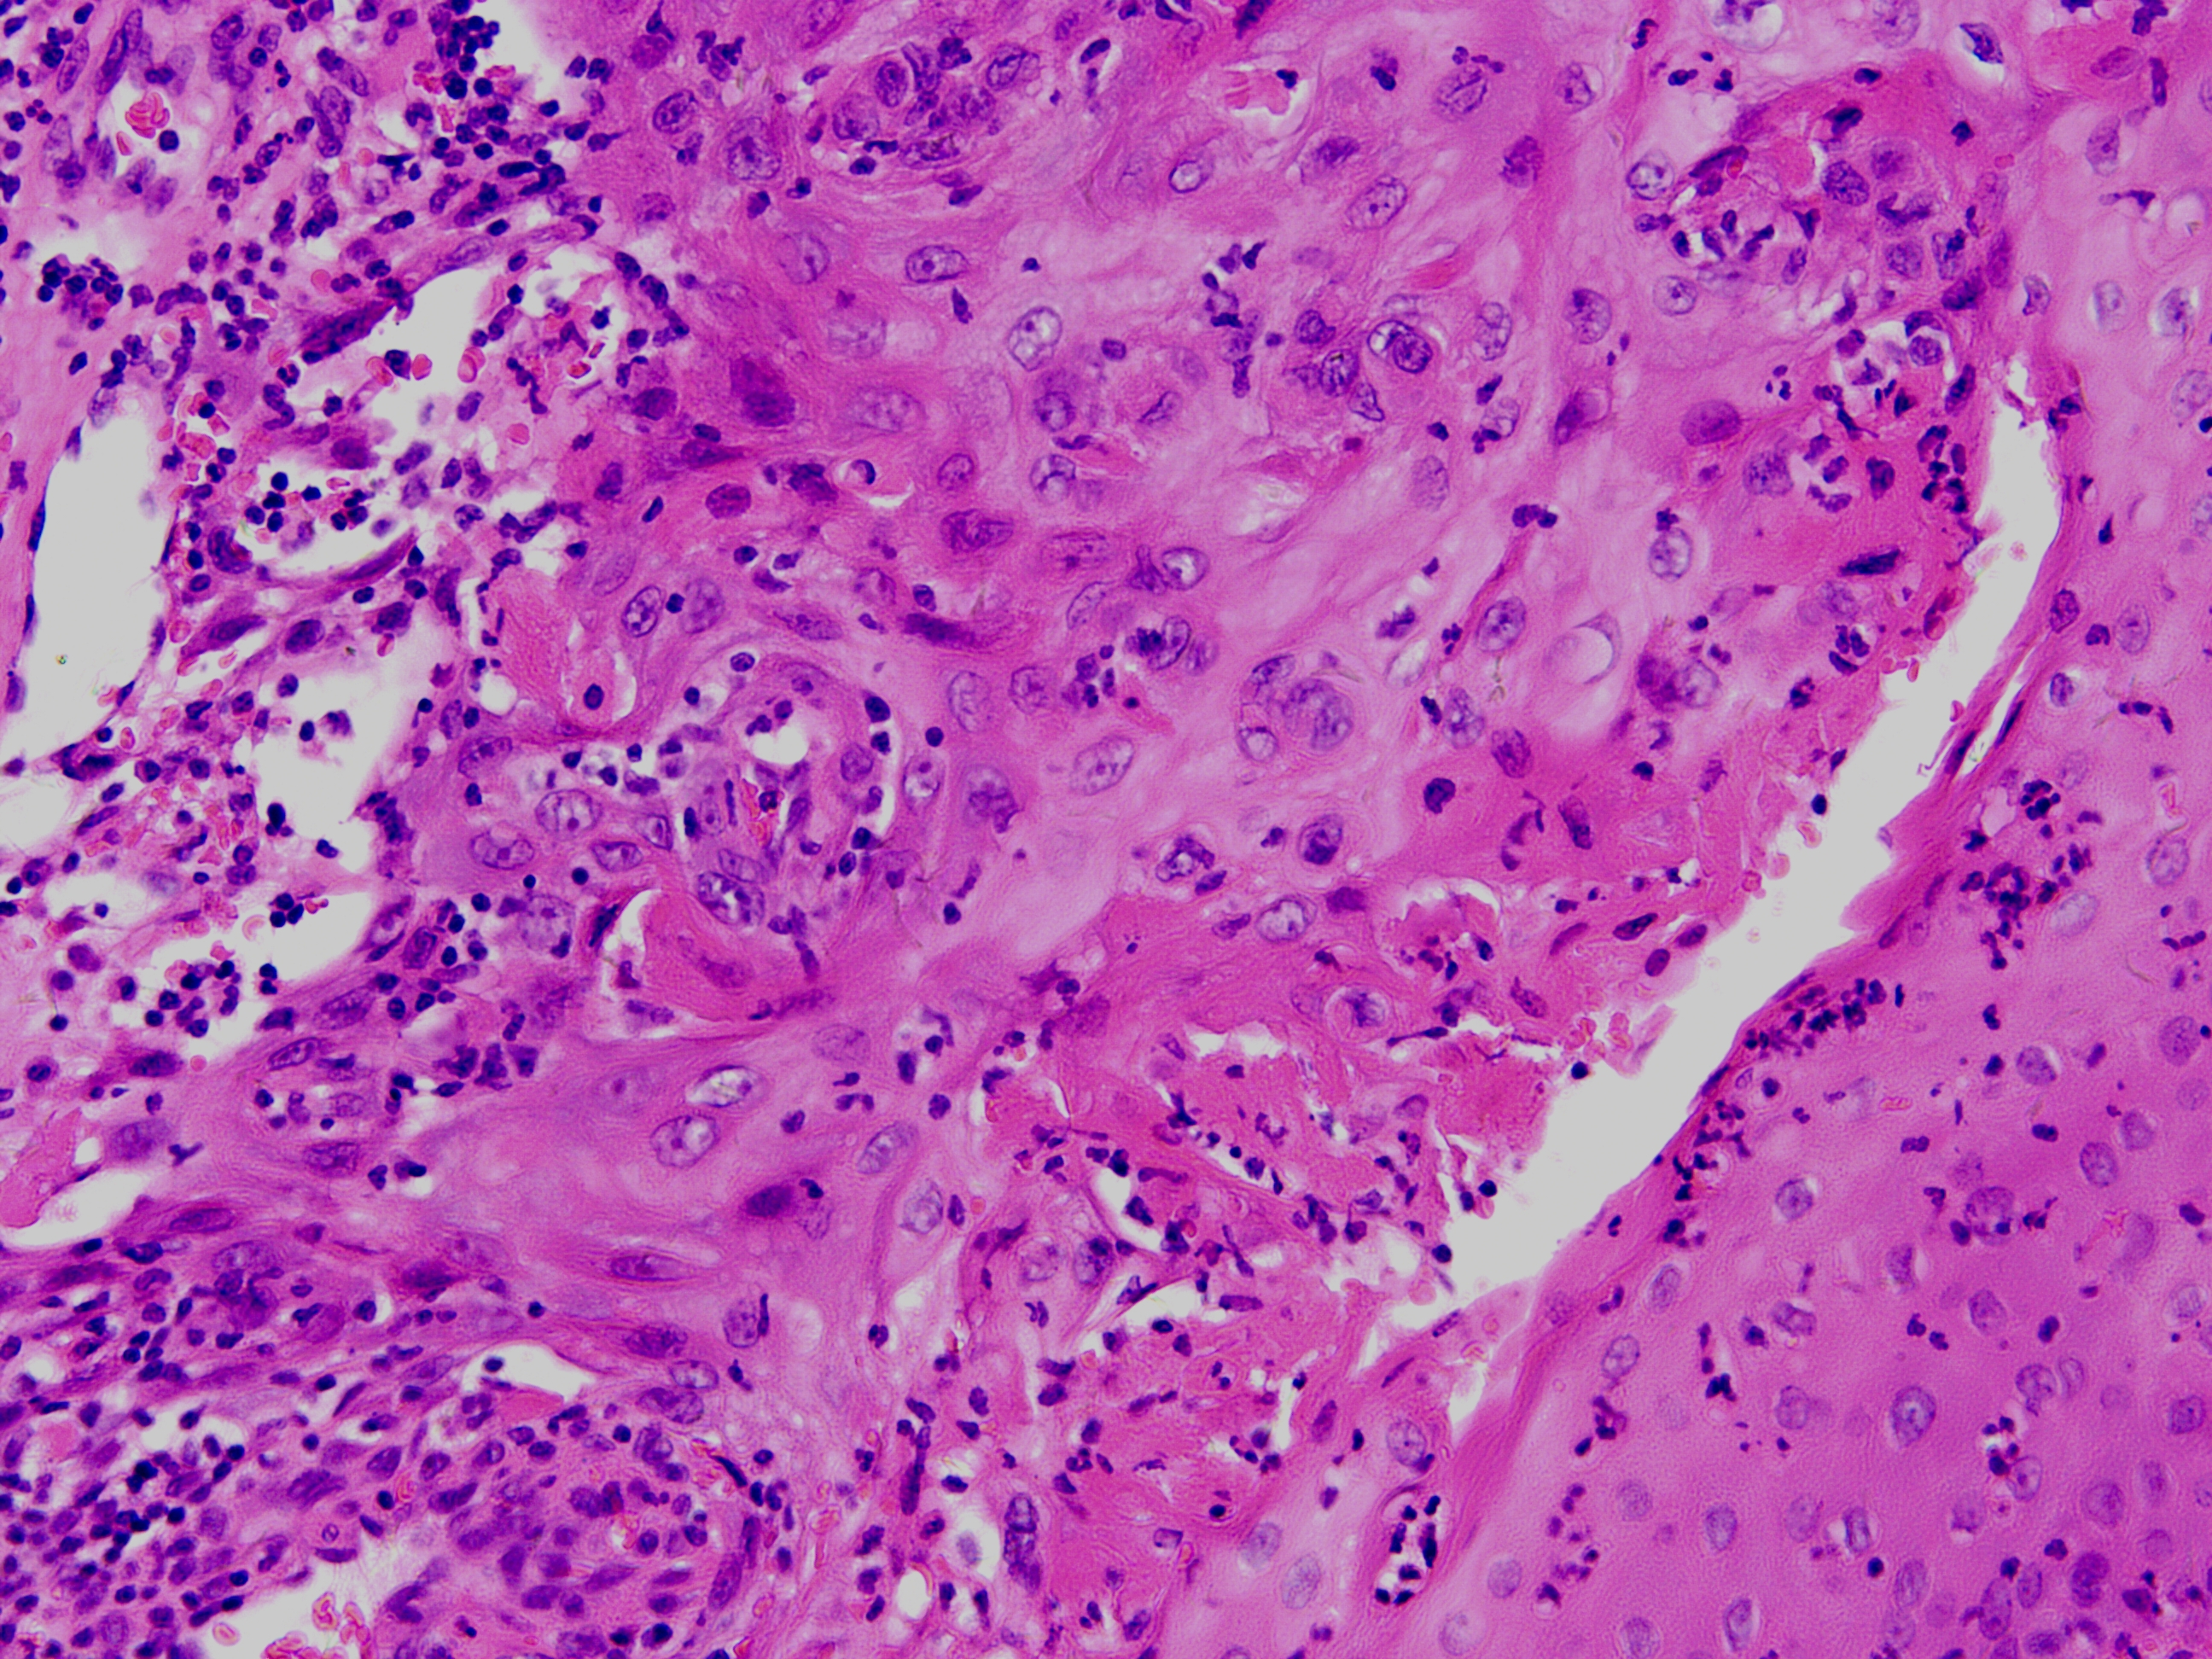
(H&E, total magnification 200×)
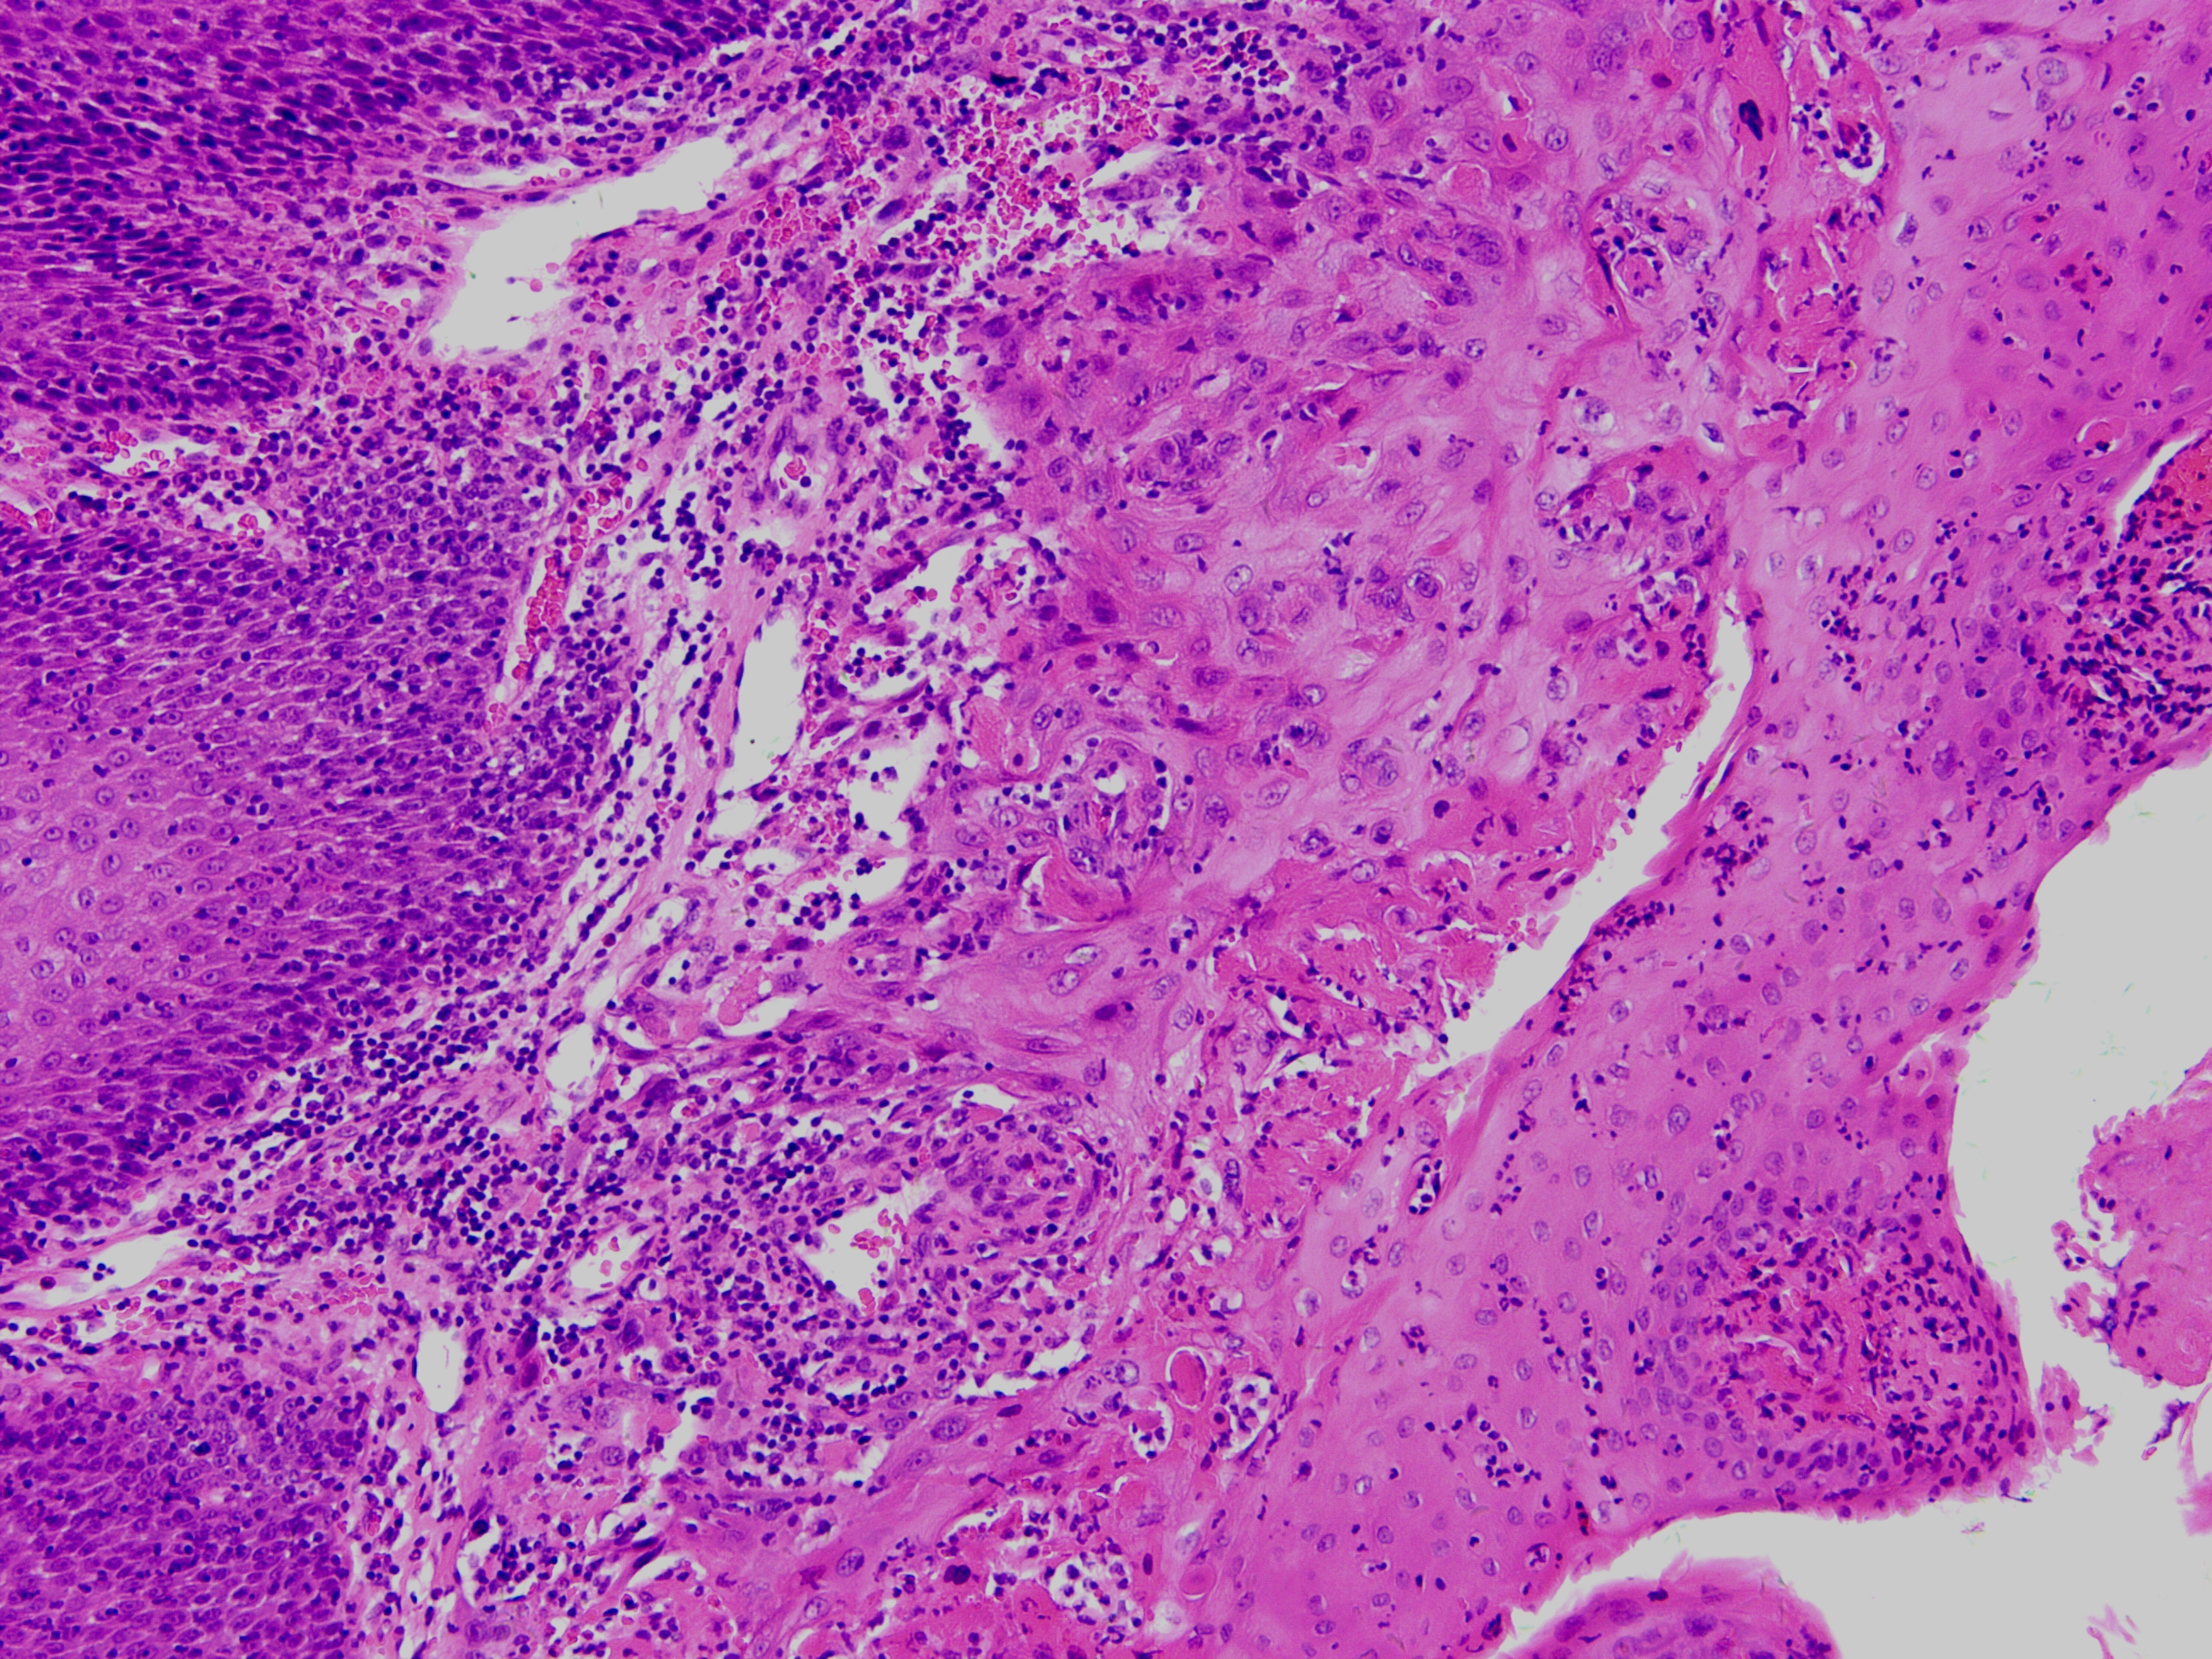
(H&E, total magnification 100×)
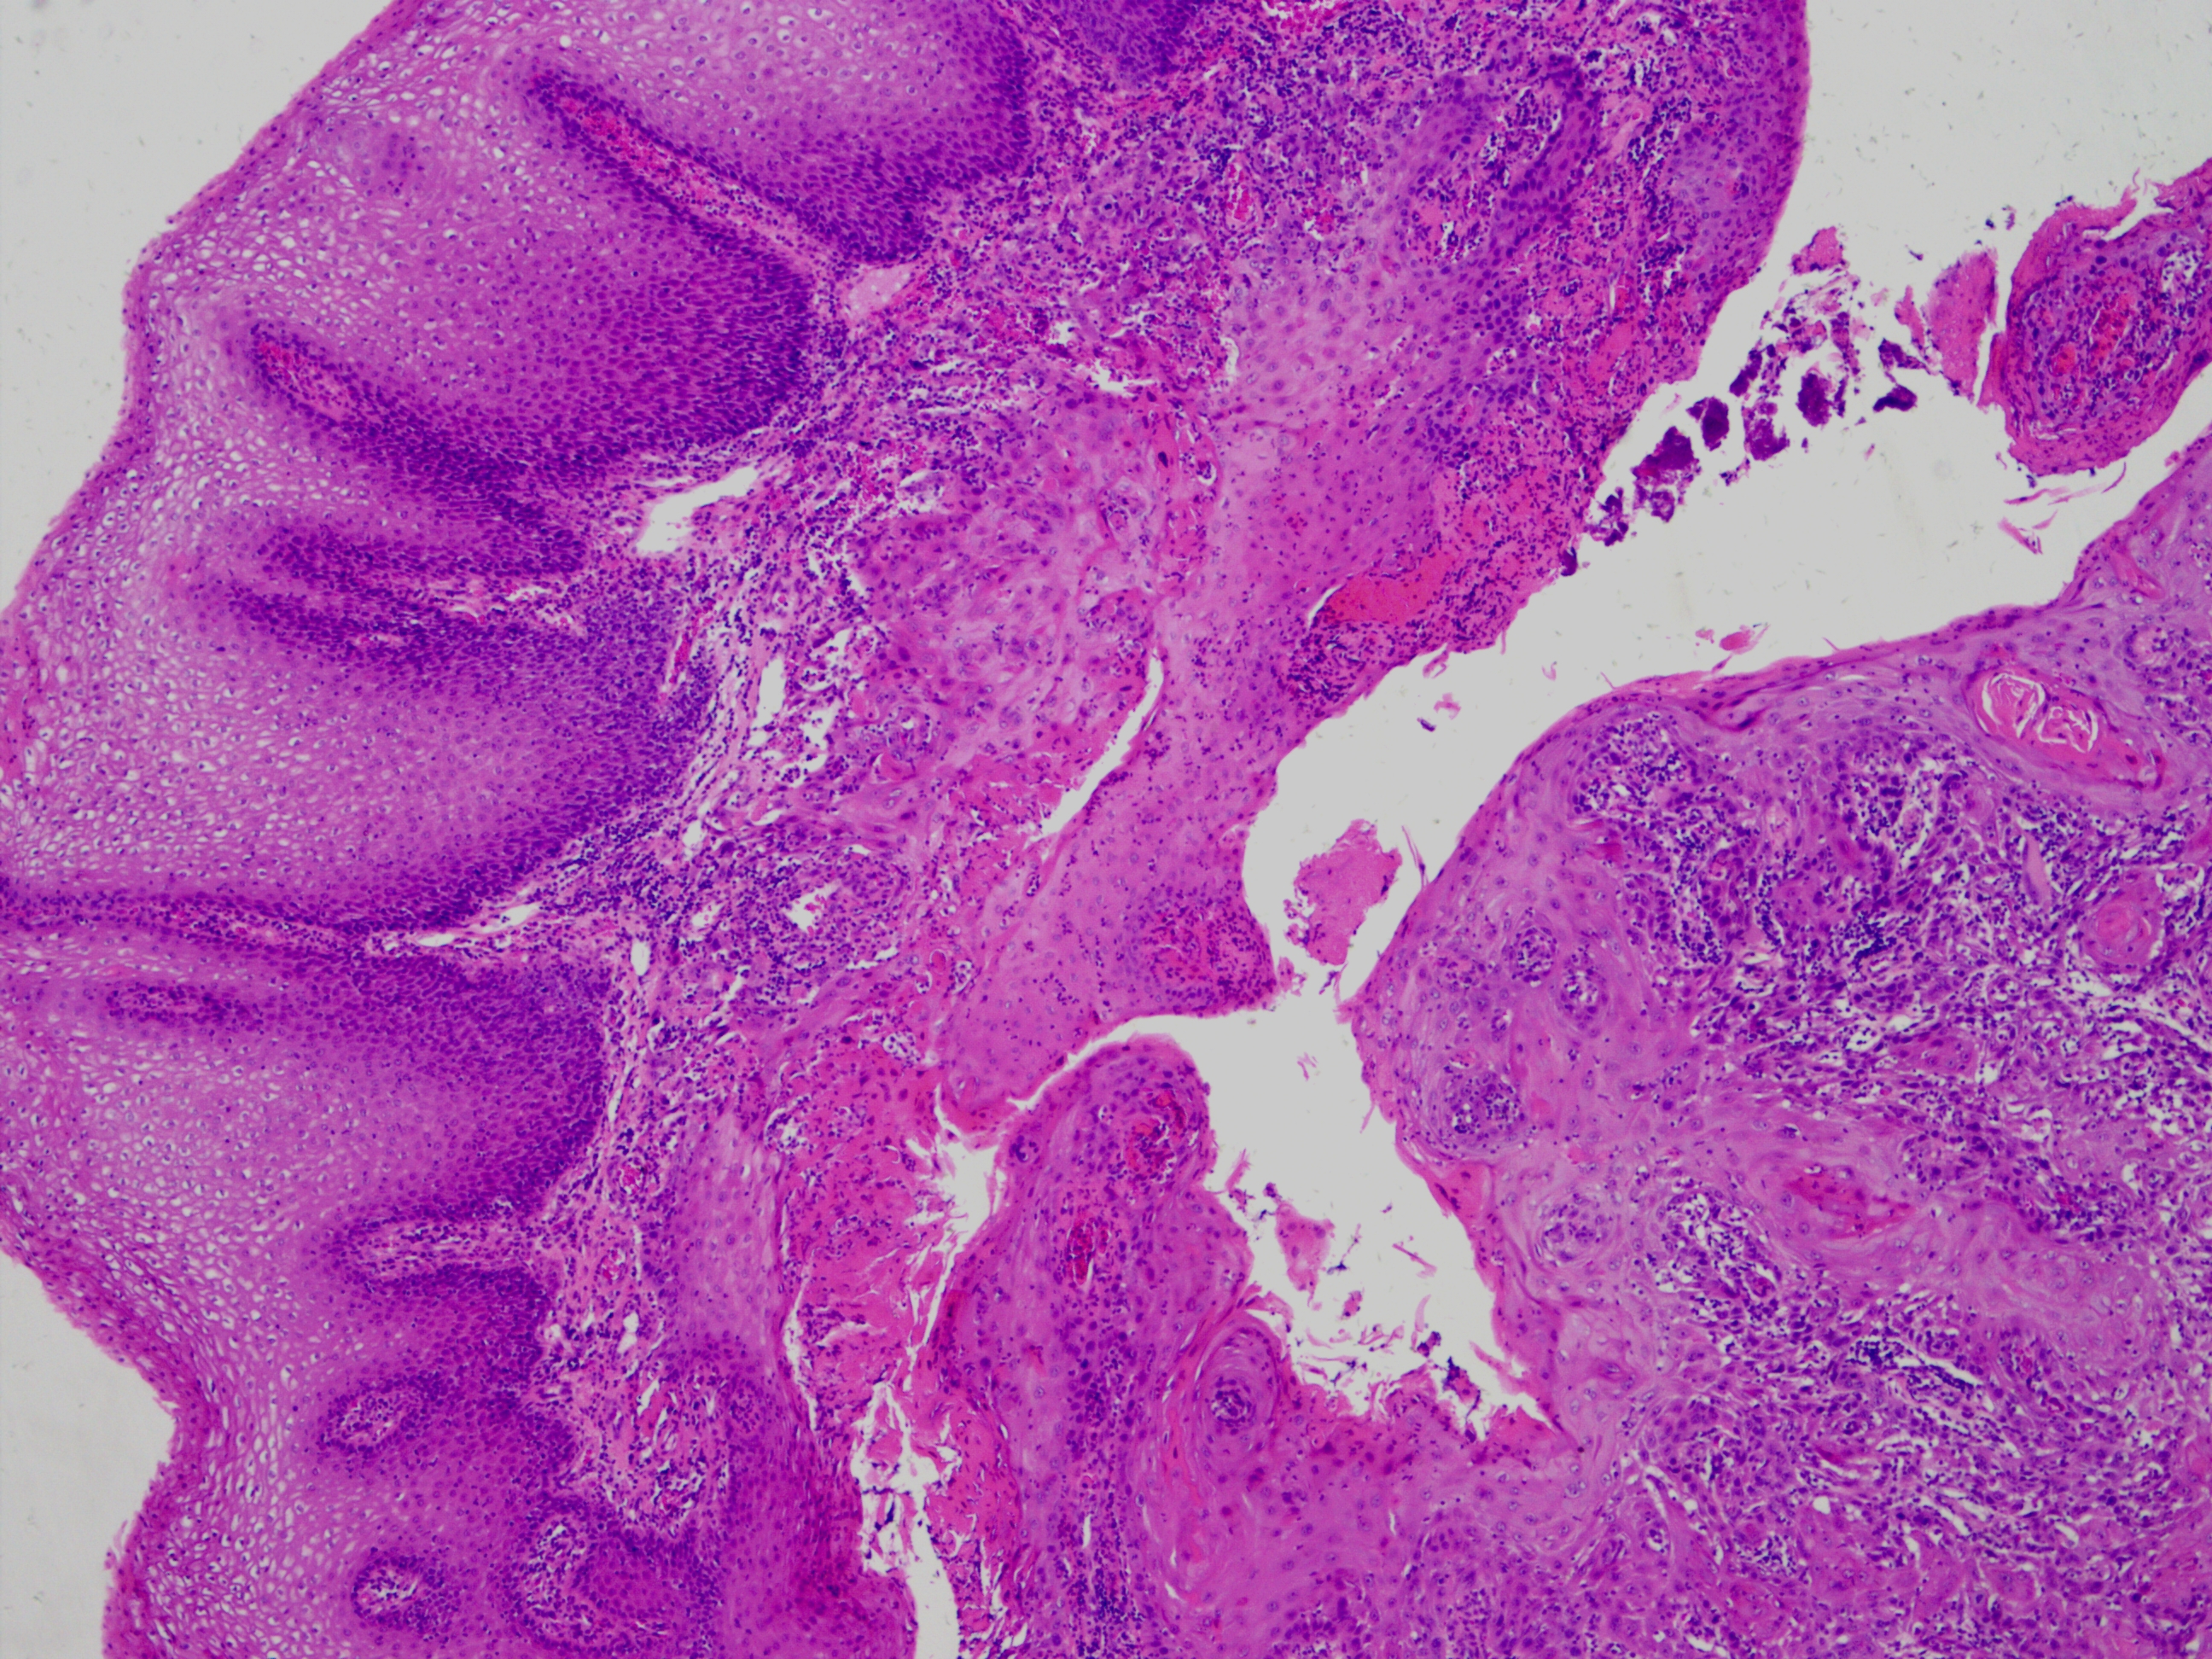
(H&E, total magnification 40×)
Light microscopy, hematoxylin and eosin stain, tissue from the tongue. In view is the lesion.
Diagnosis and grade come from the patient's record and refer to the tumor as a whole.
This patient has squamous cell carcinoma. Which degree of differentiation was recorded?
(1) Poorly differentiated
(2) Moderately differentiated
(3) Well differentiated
Moderately differentiated (option 2).